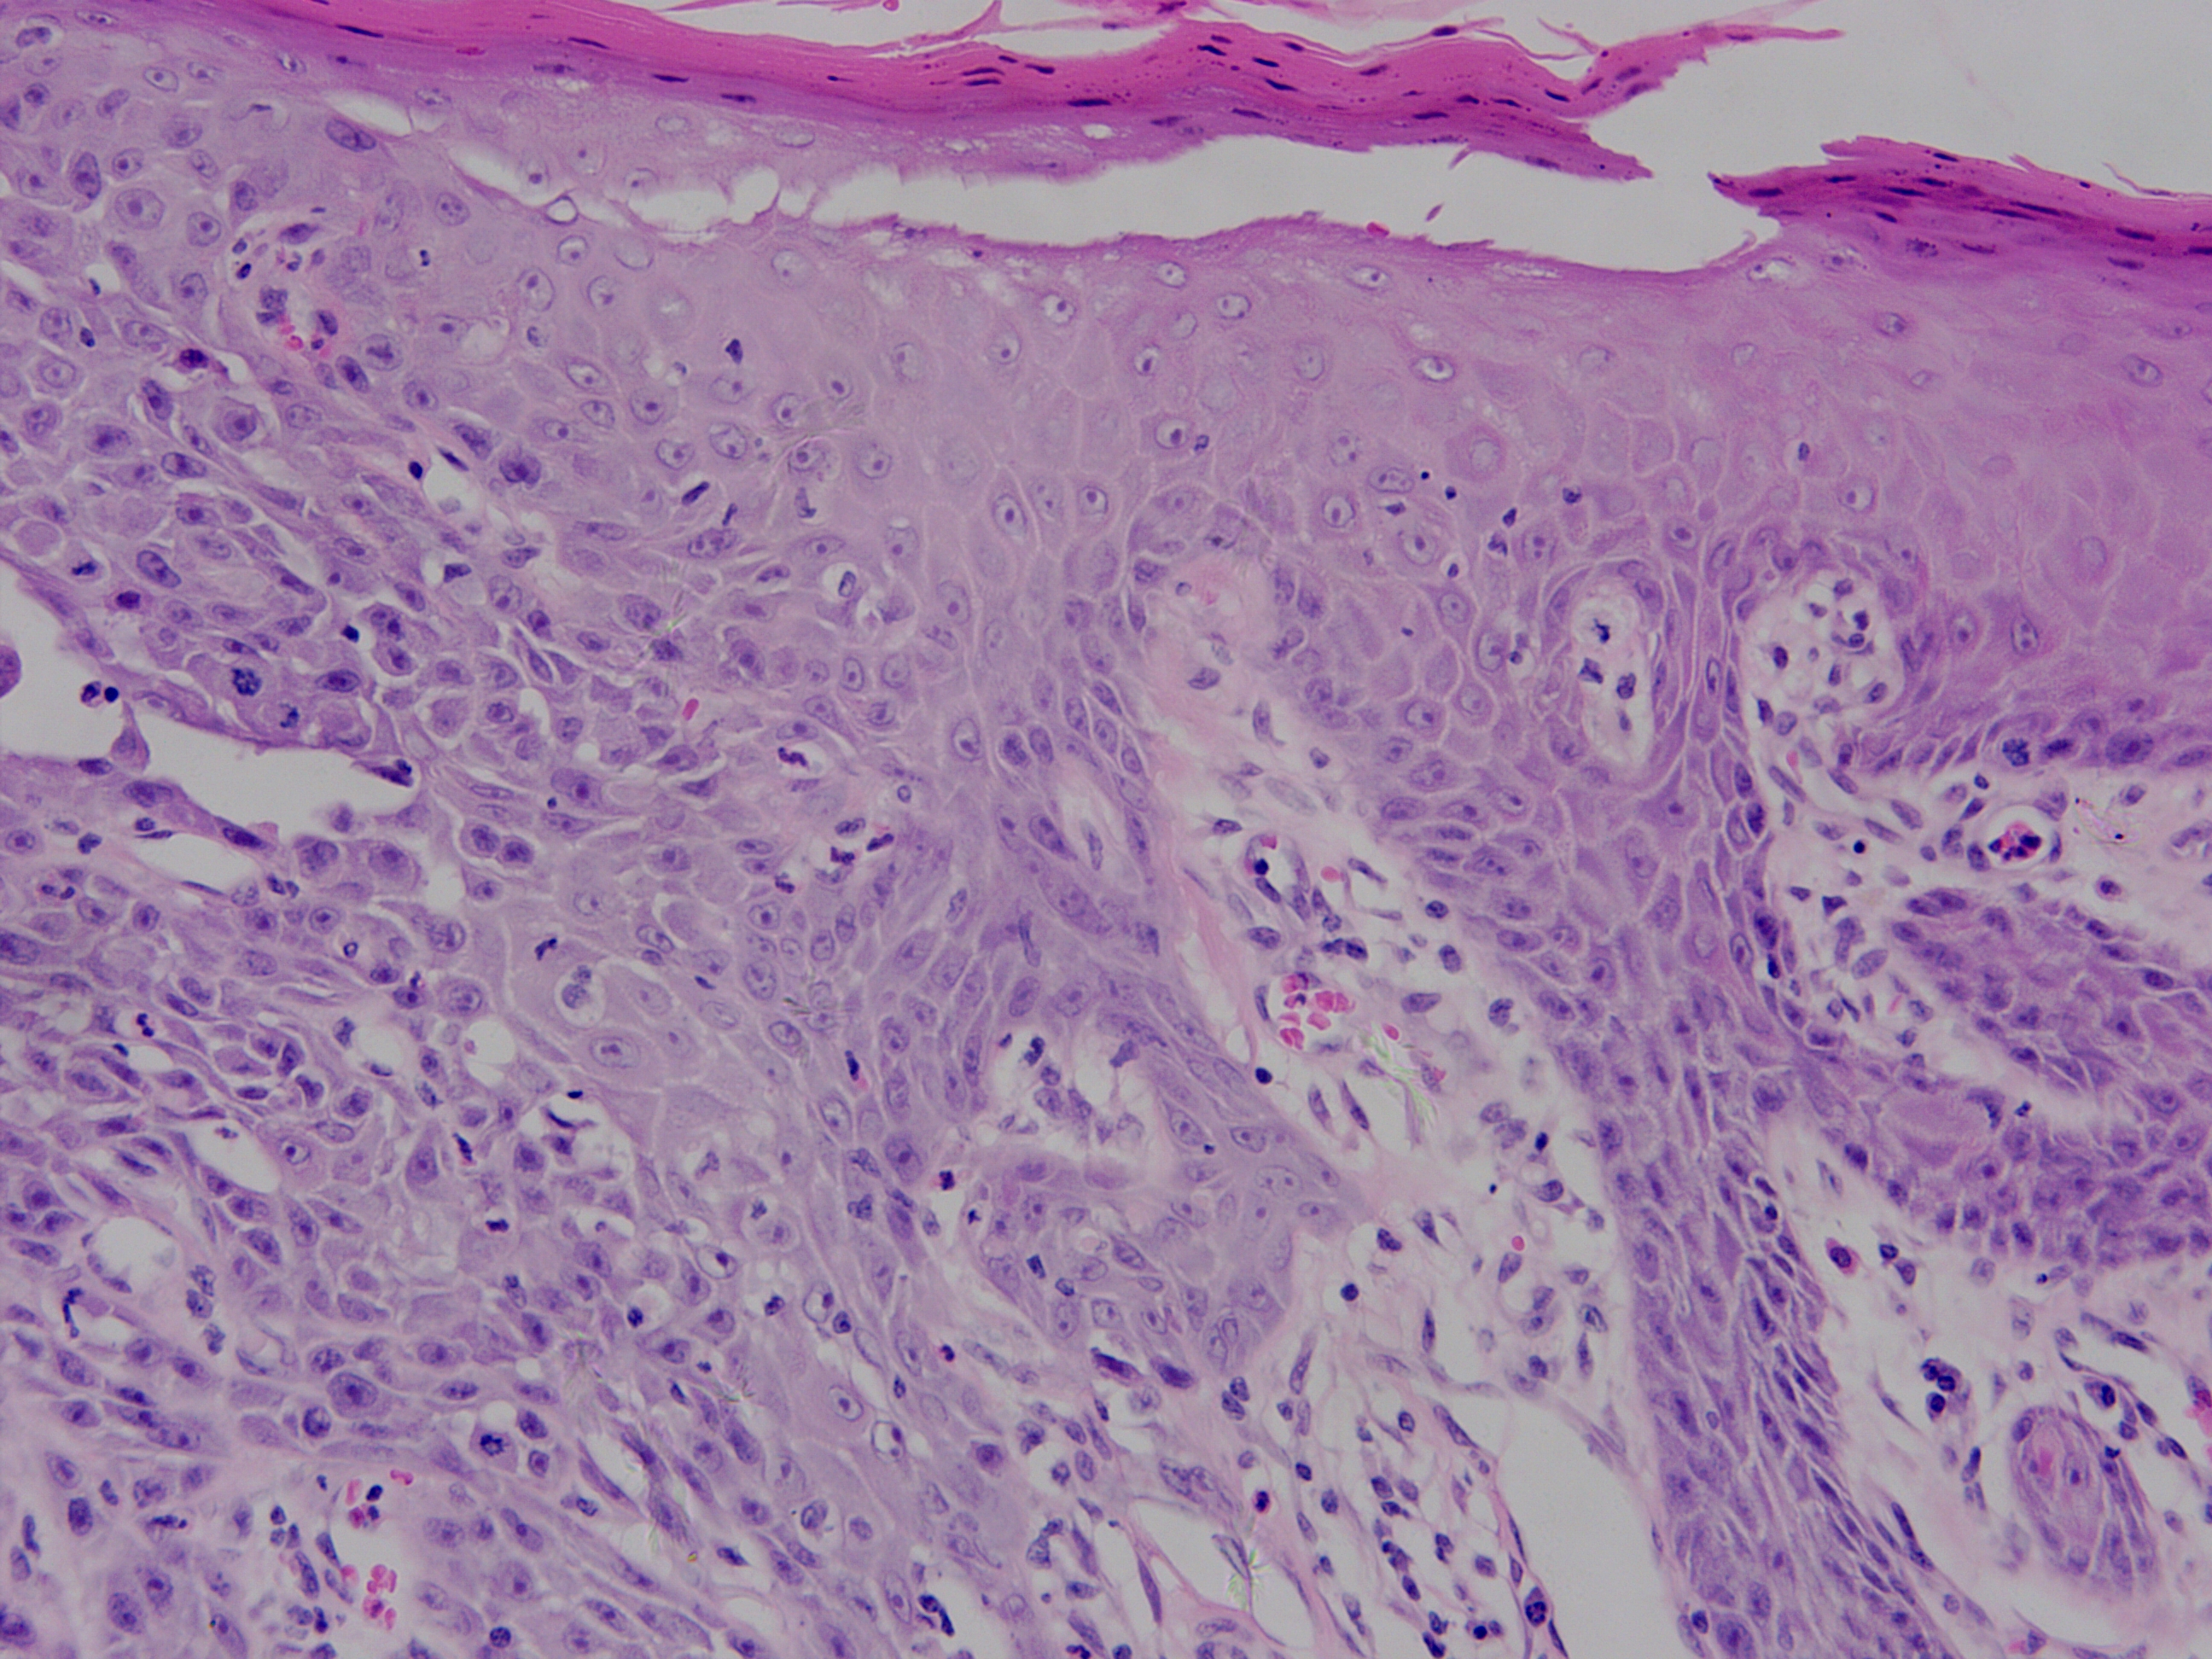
Figure 1. H&E, ×200.
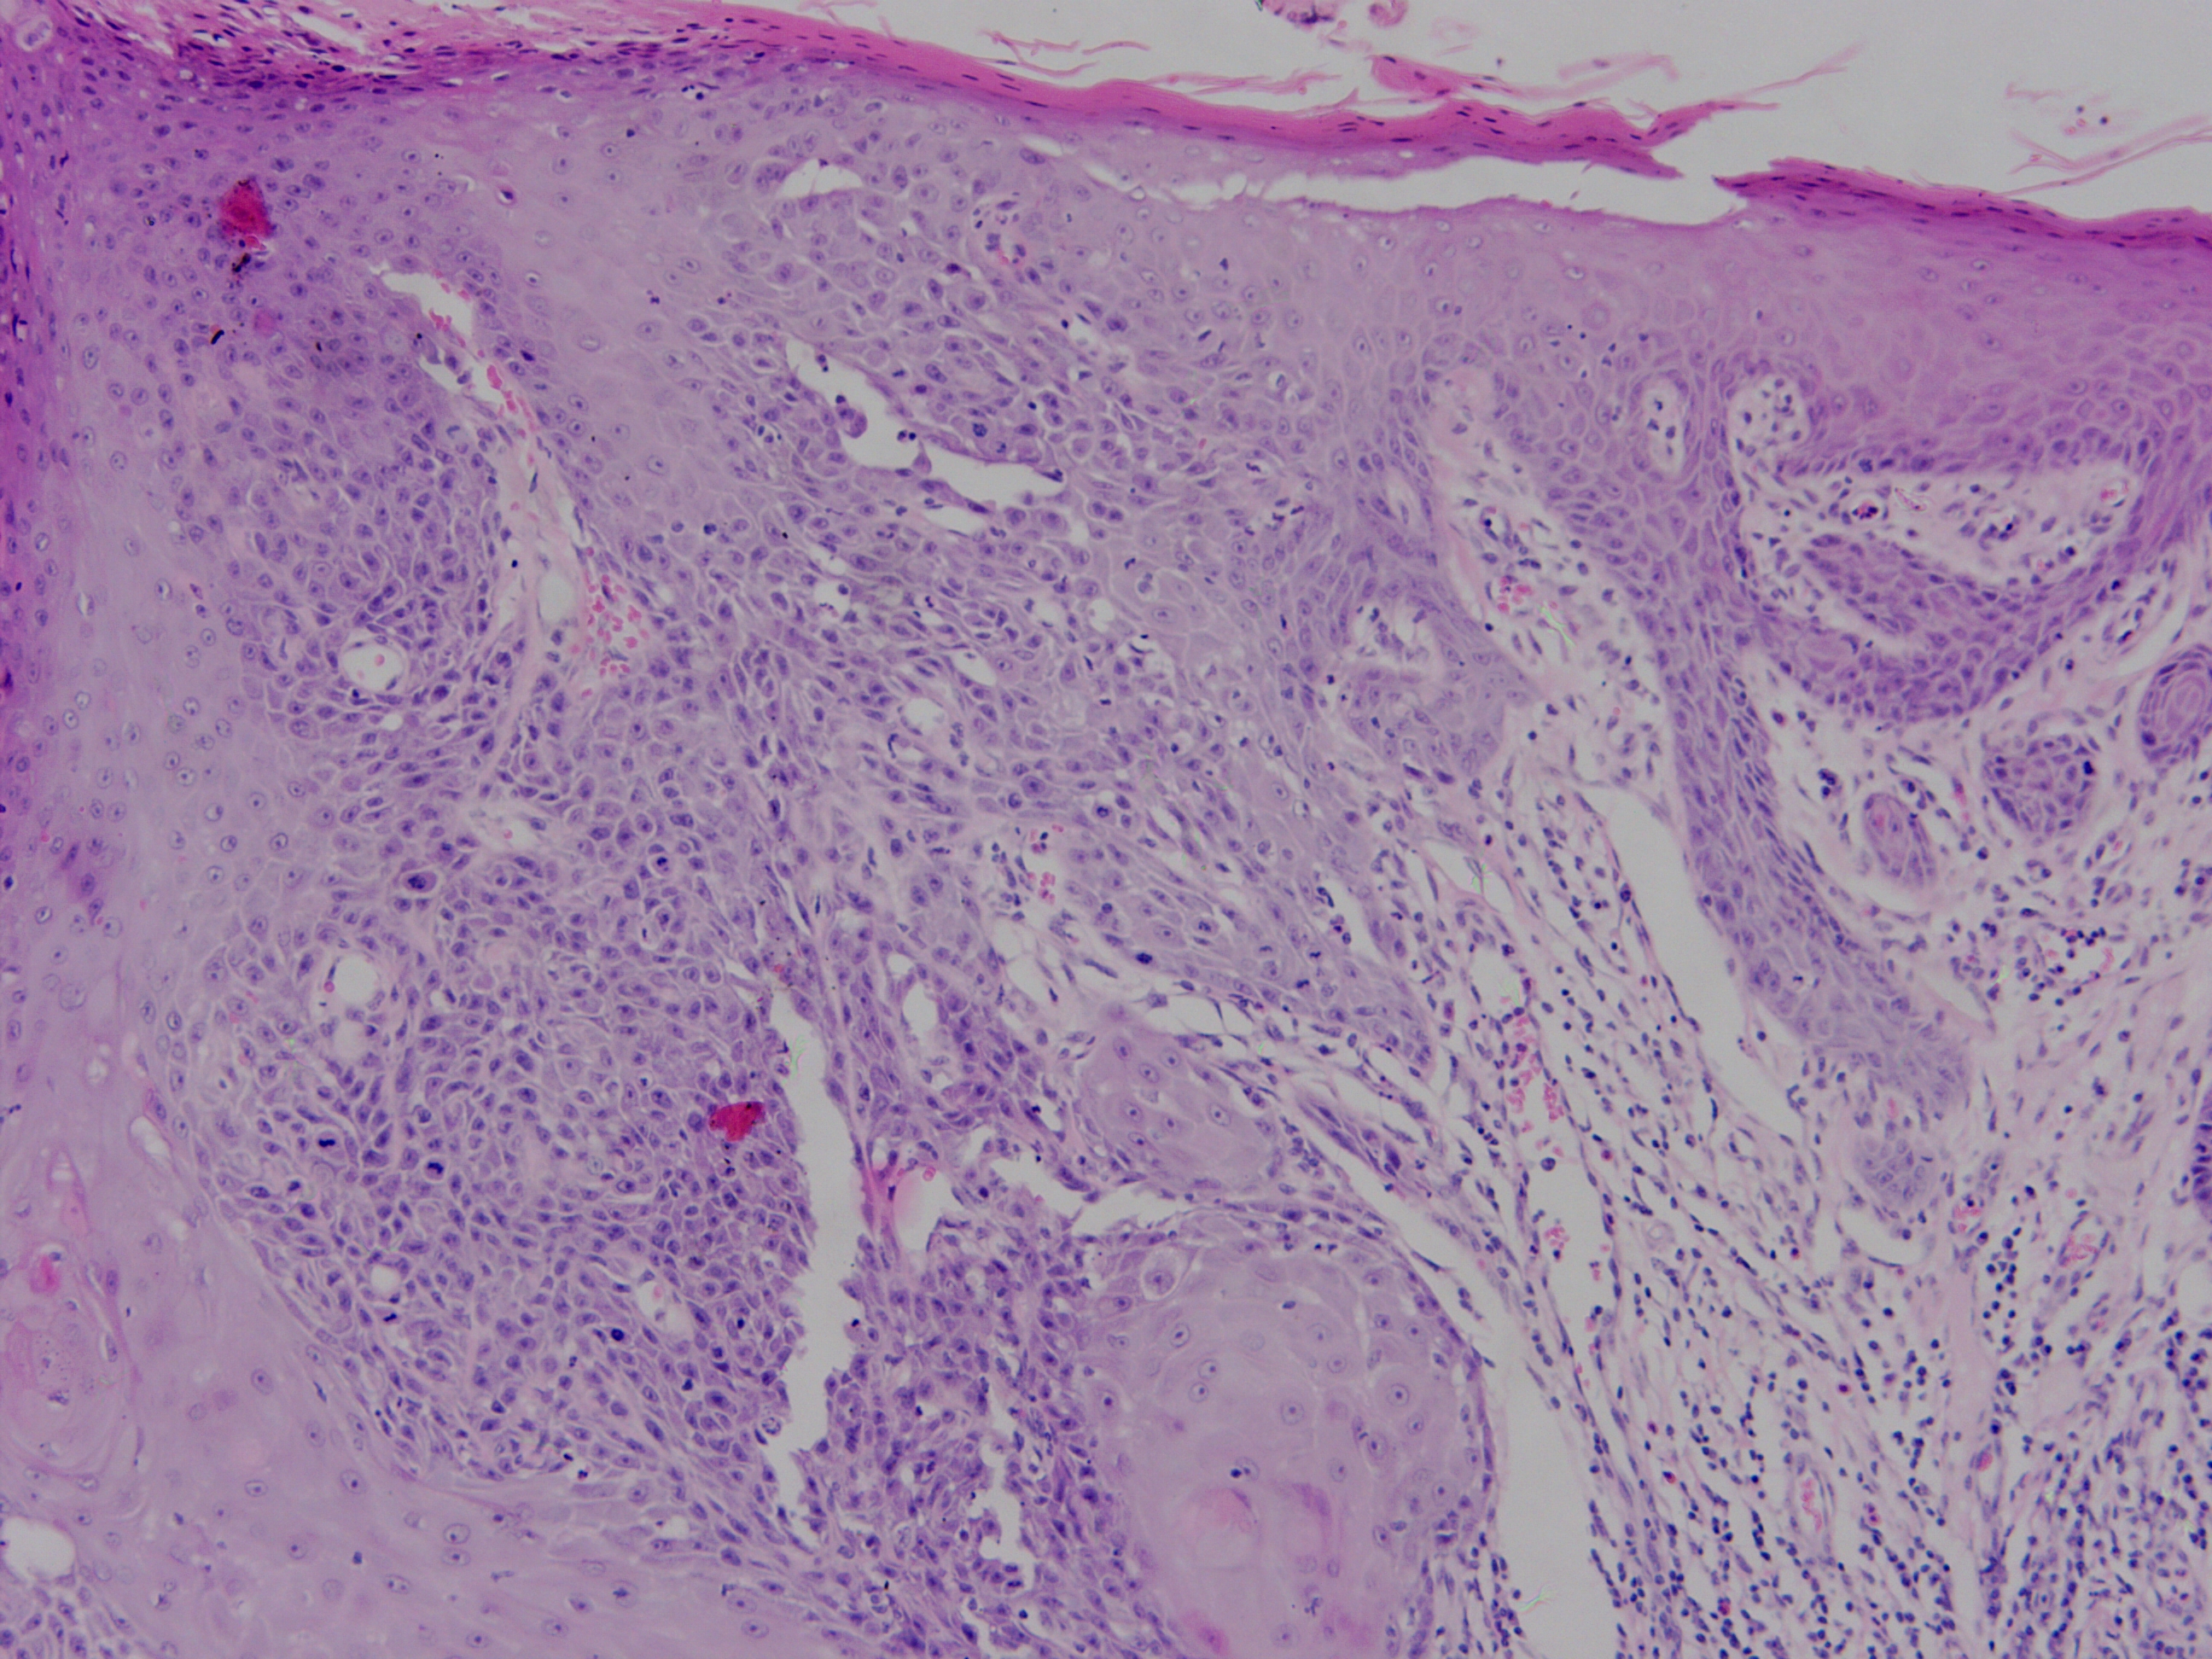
Figure 2. H&E, ×100.
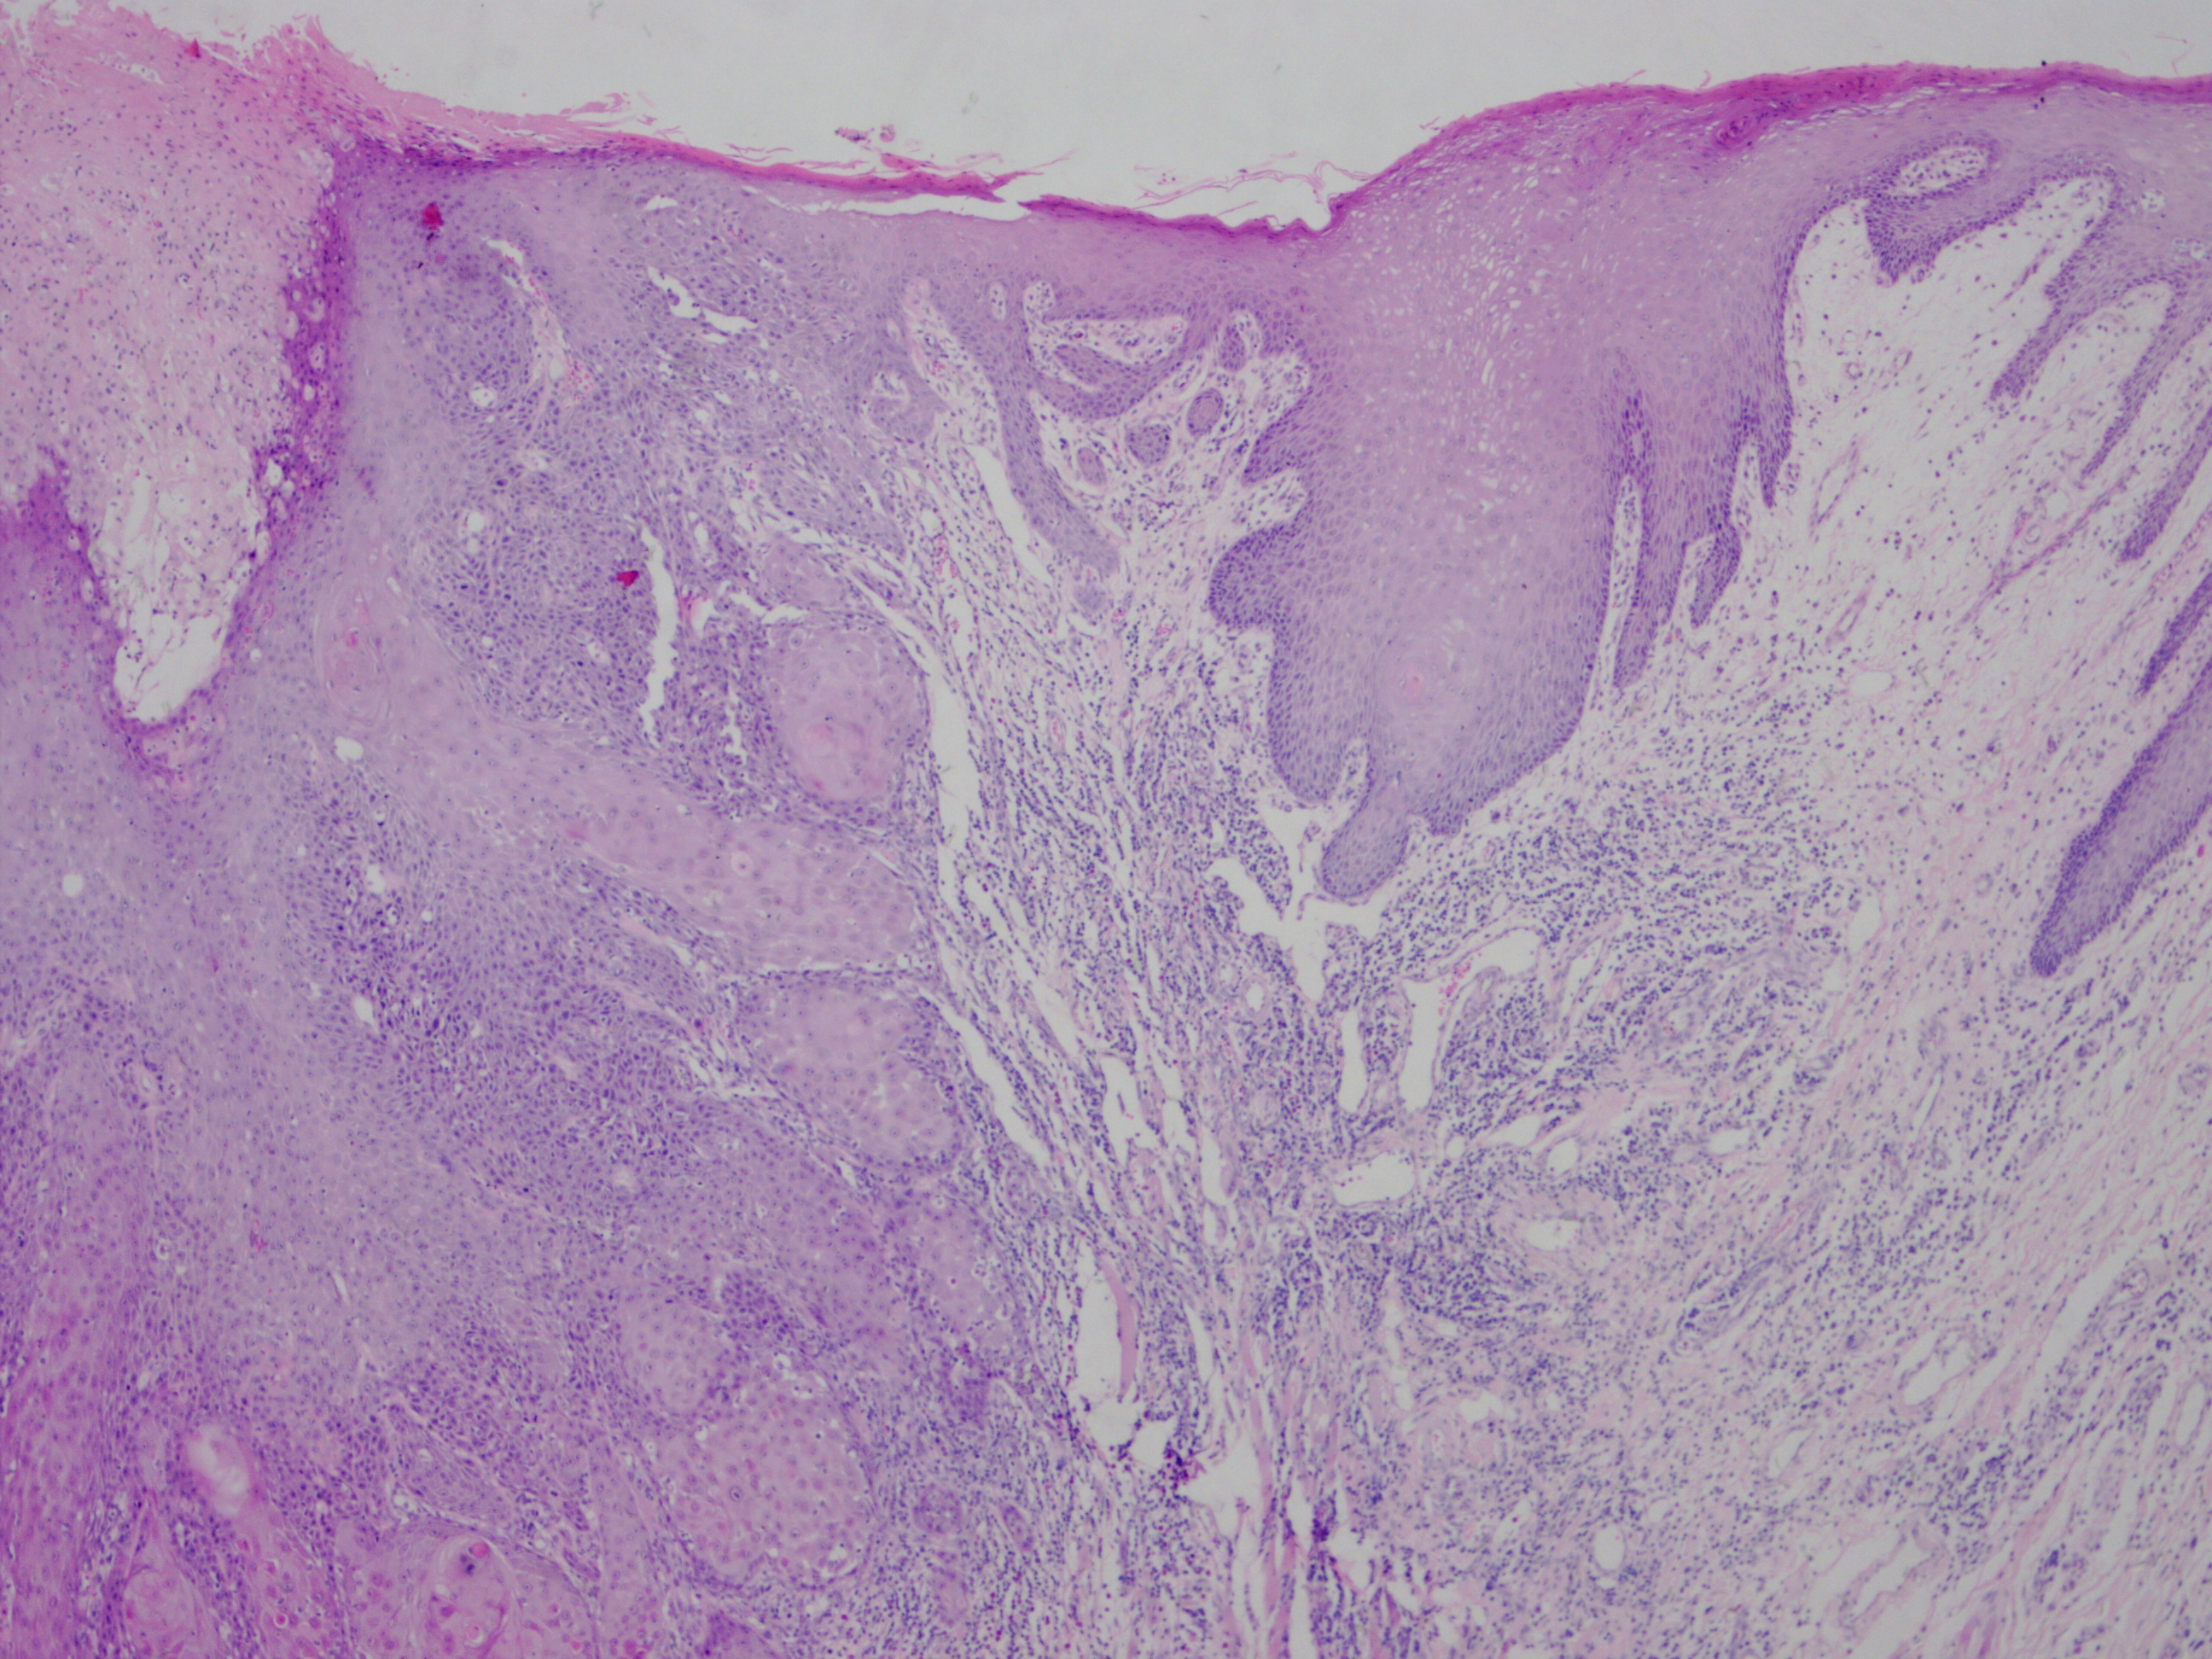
Figure 3. H&E, ×40.
Formalin-fixed, paraffin-embedded tissue from the tongue, stained with H&E; three views of one area from the tumor.
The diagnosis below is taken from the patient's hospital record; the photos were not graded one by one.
The diagnosis is moderately differentiated oral squamous cell carcinoma.